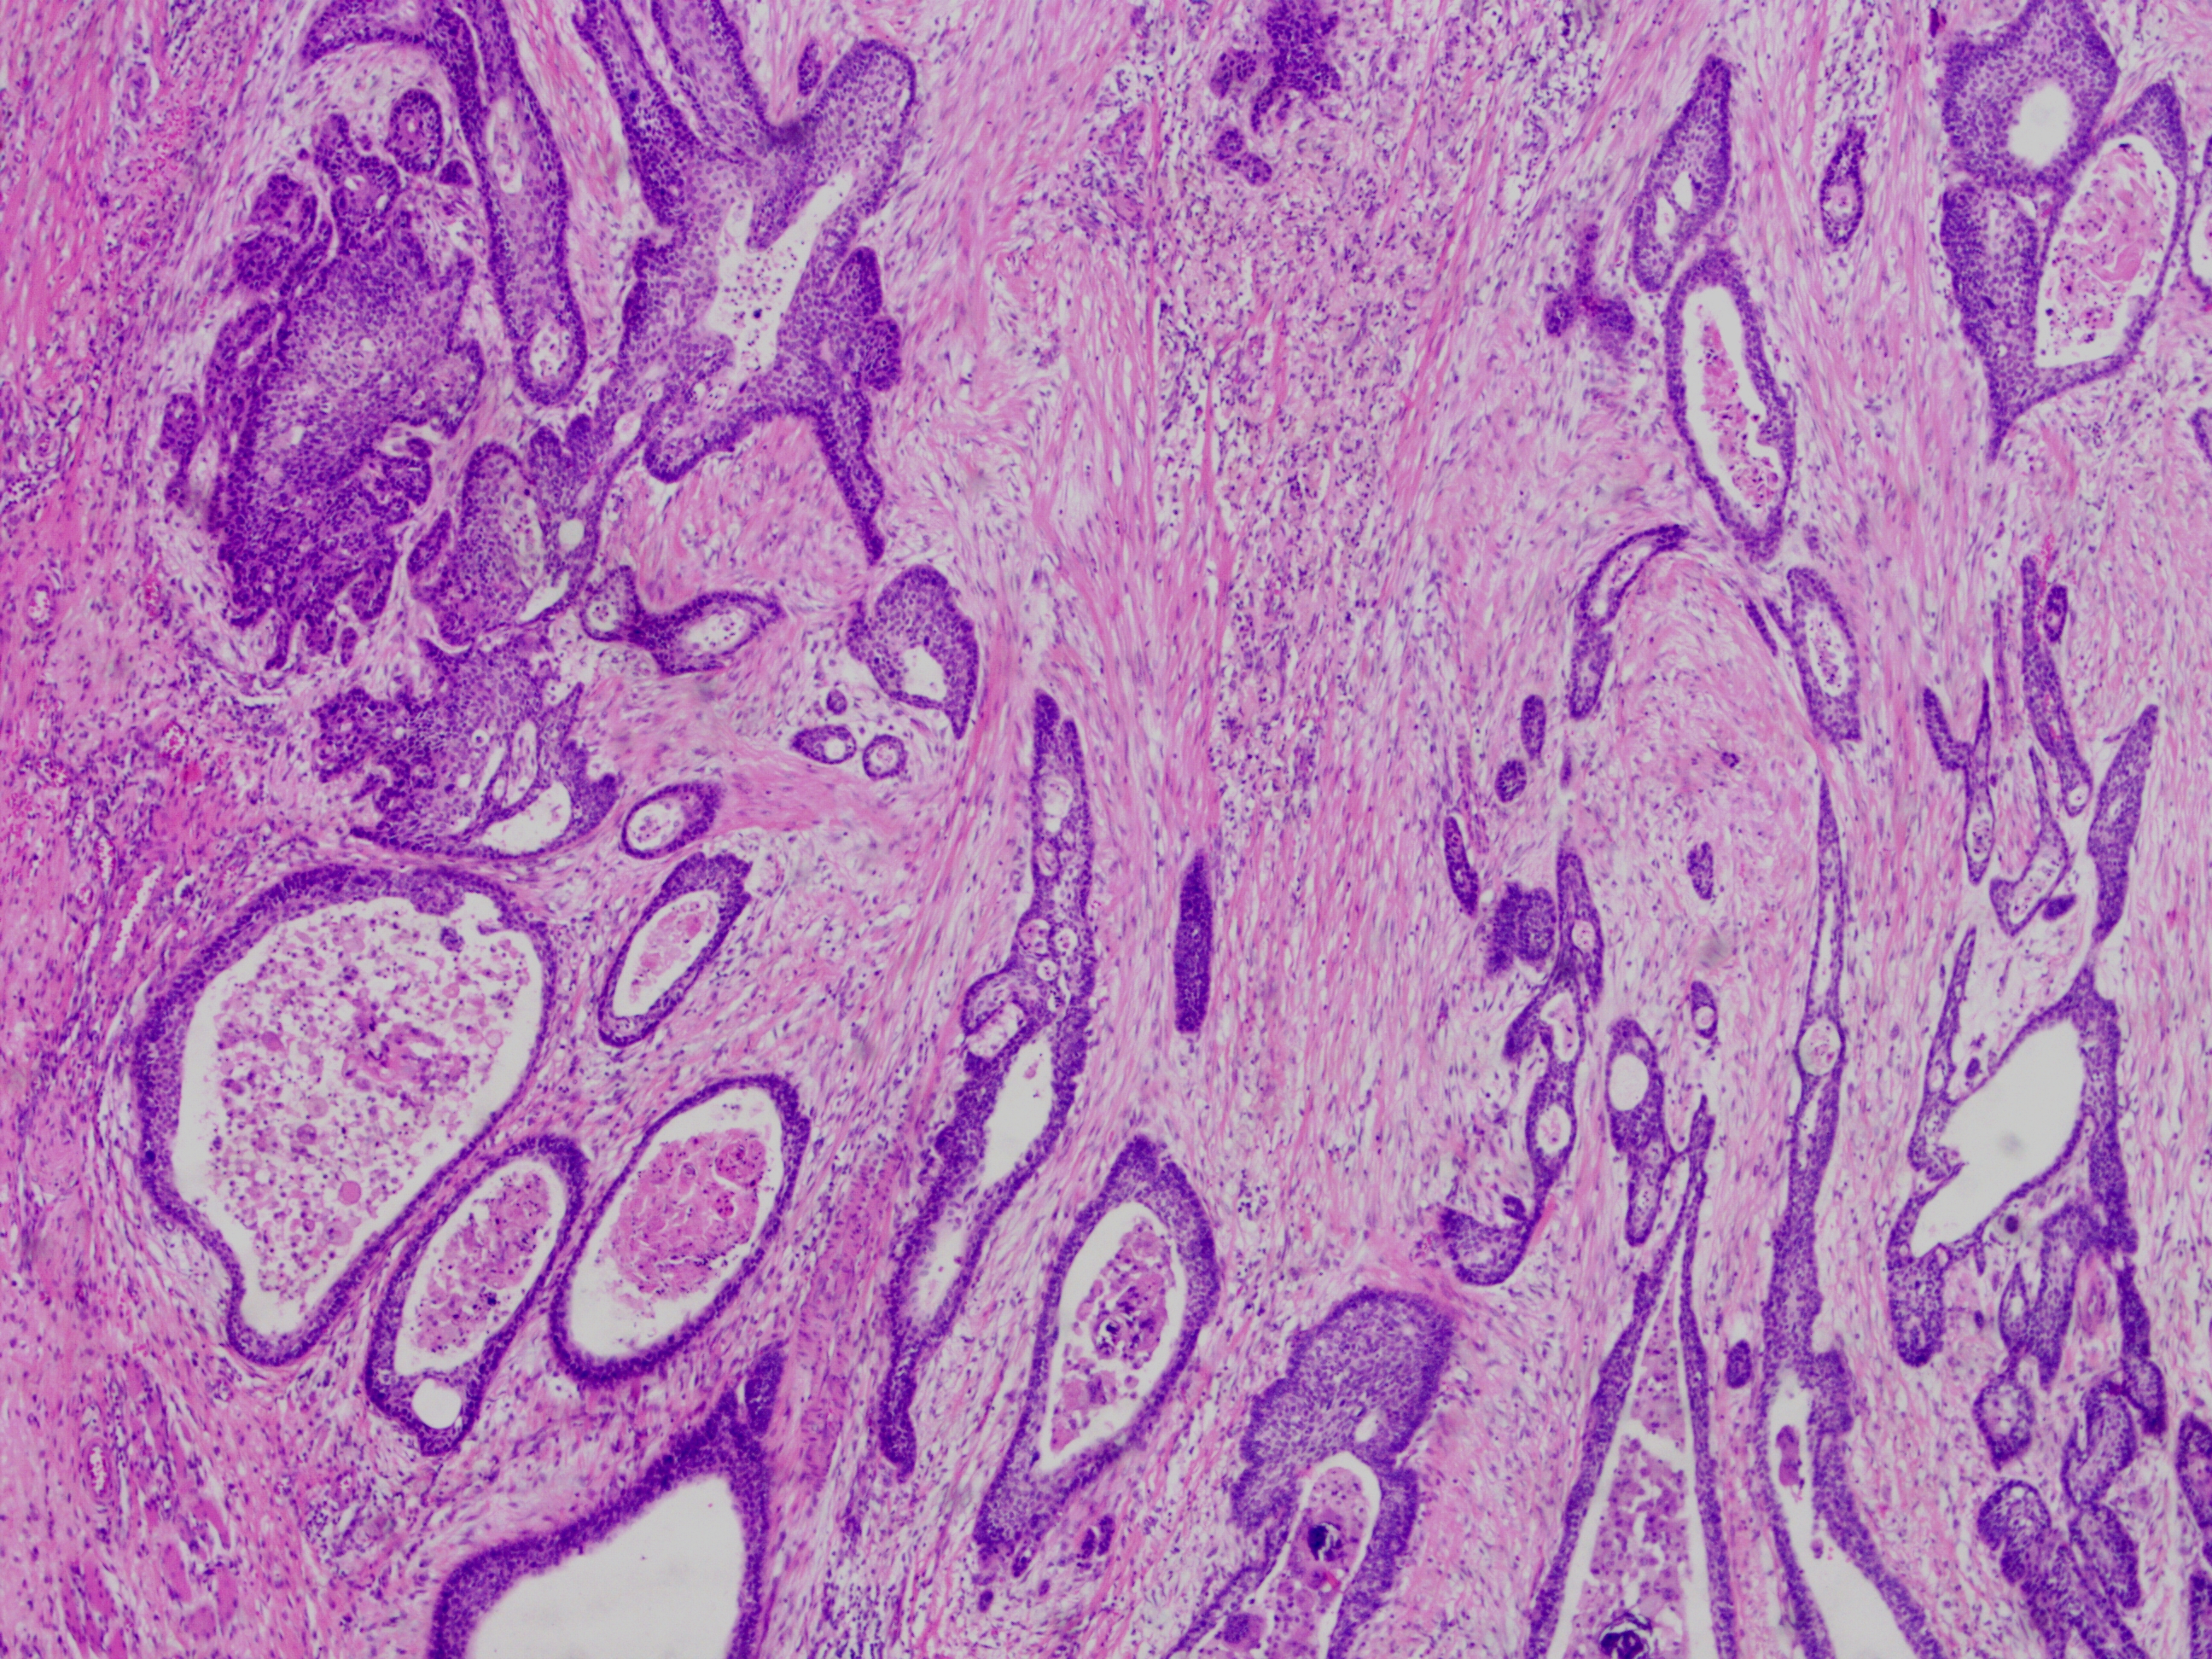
Above: 4× objective.
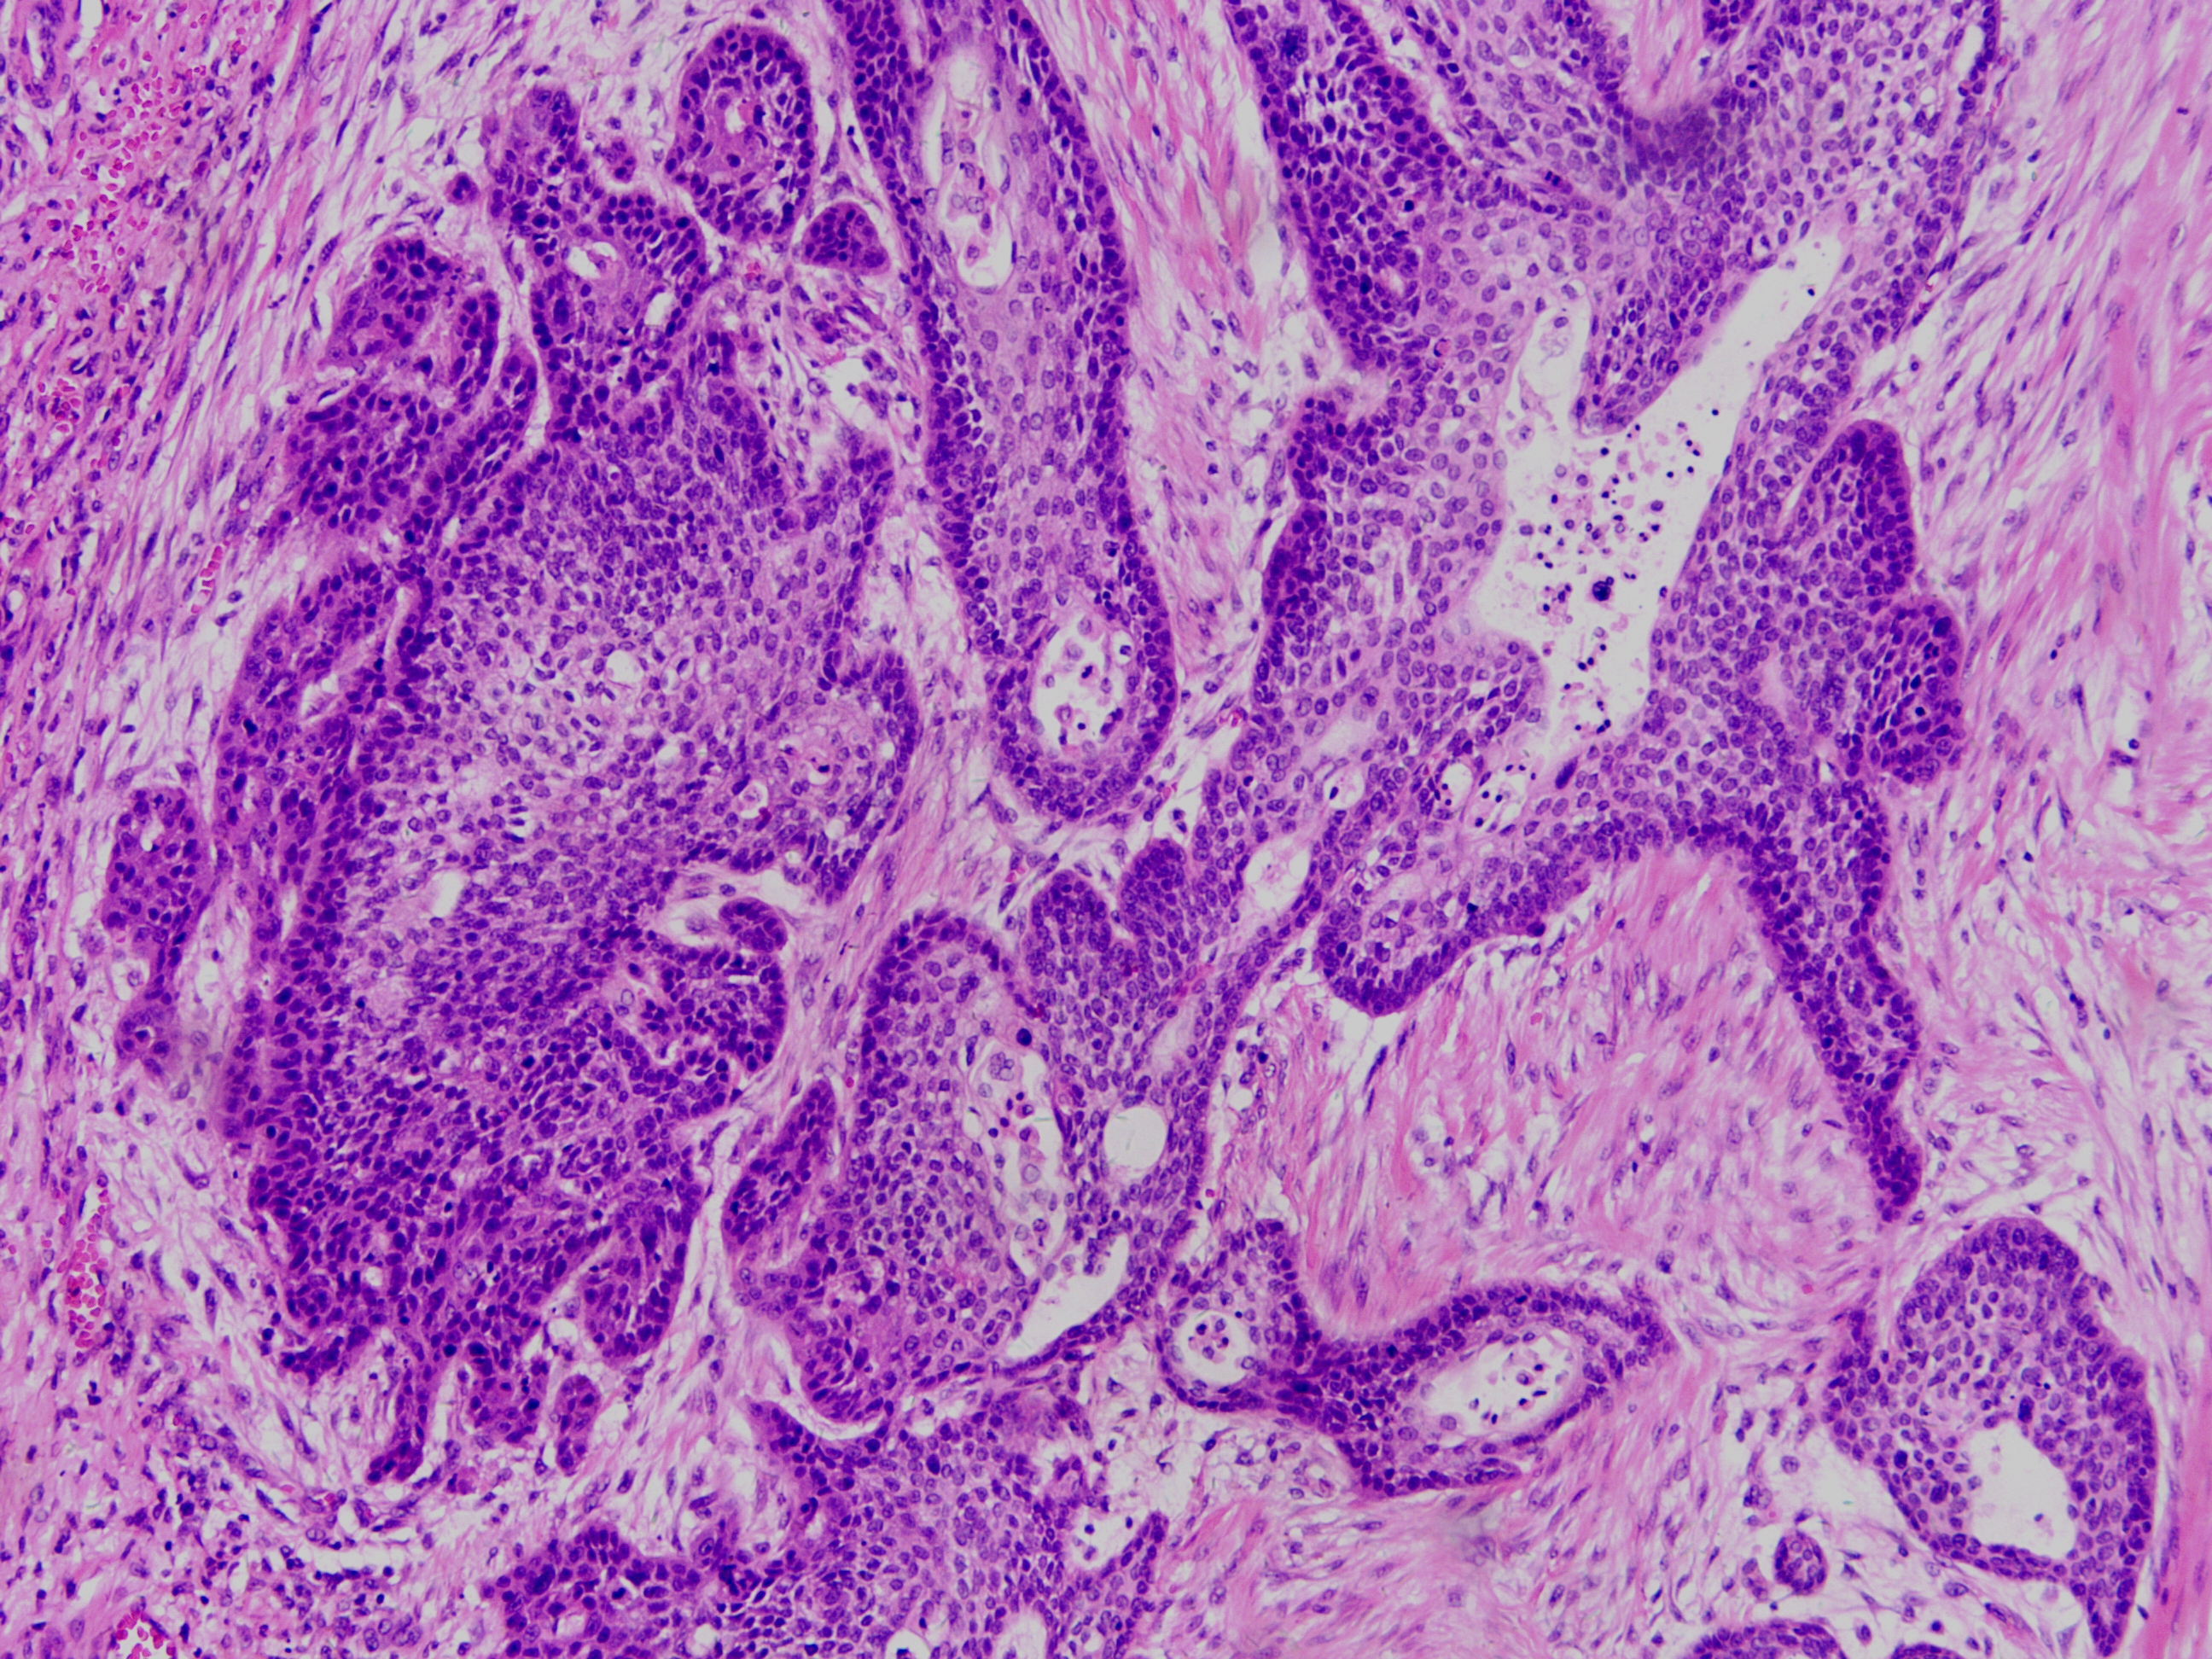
Above: 10× objective.
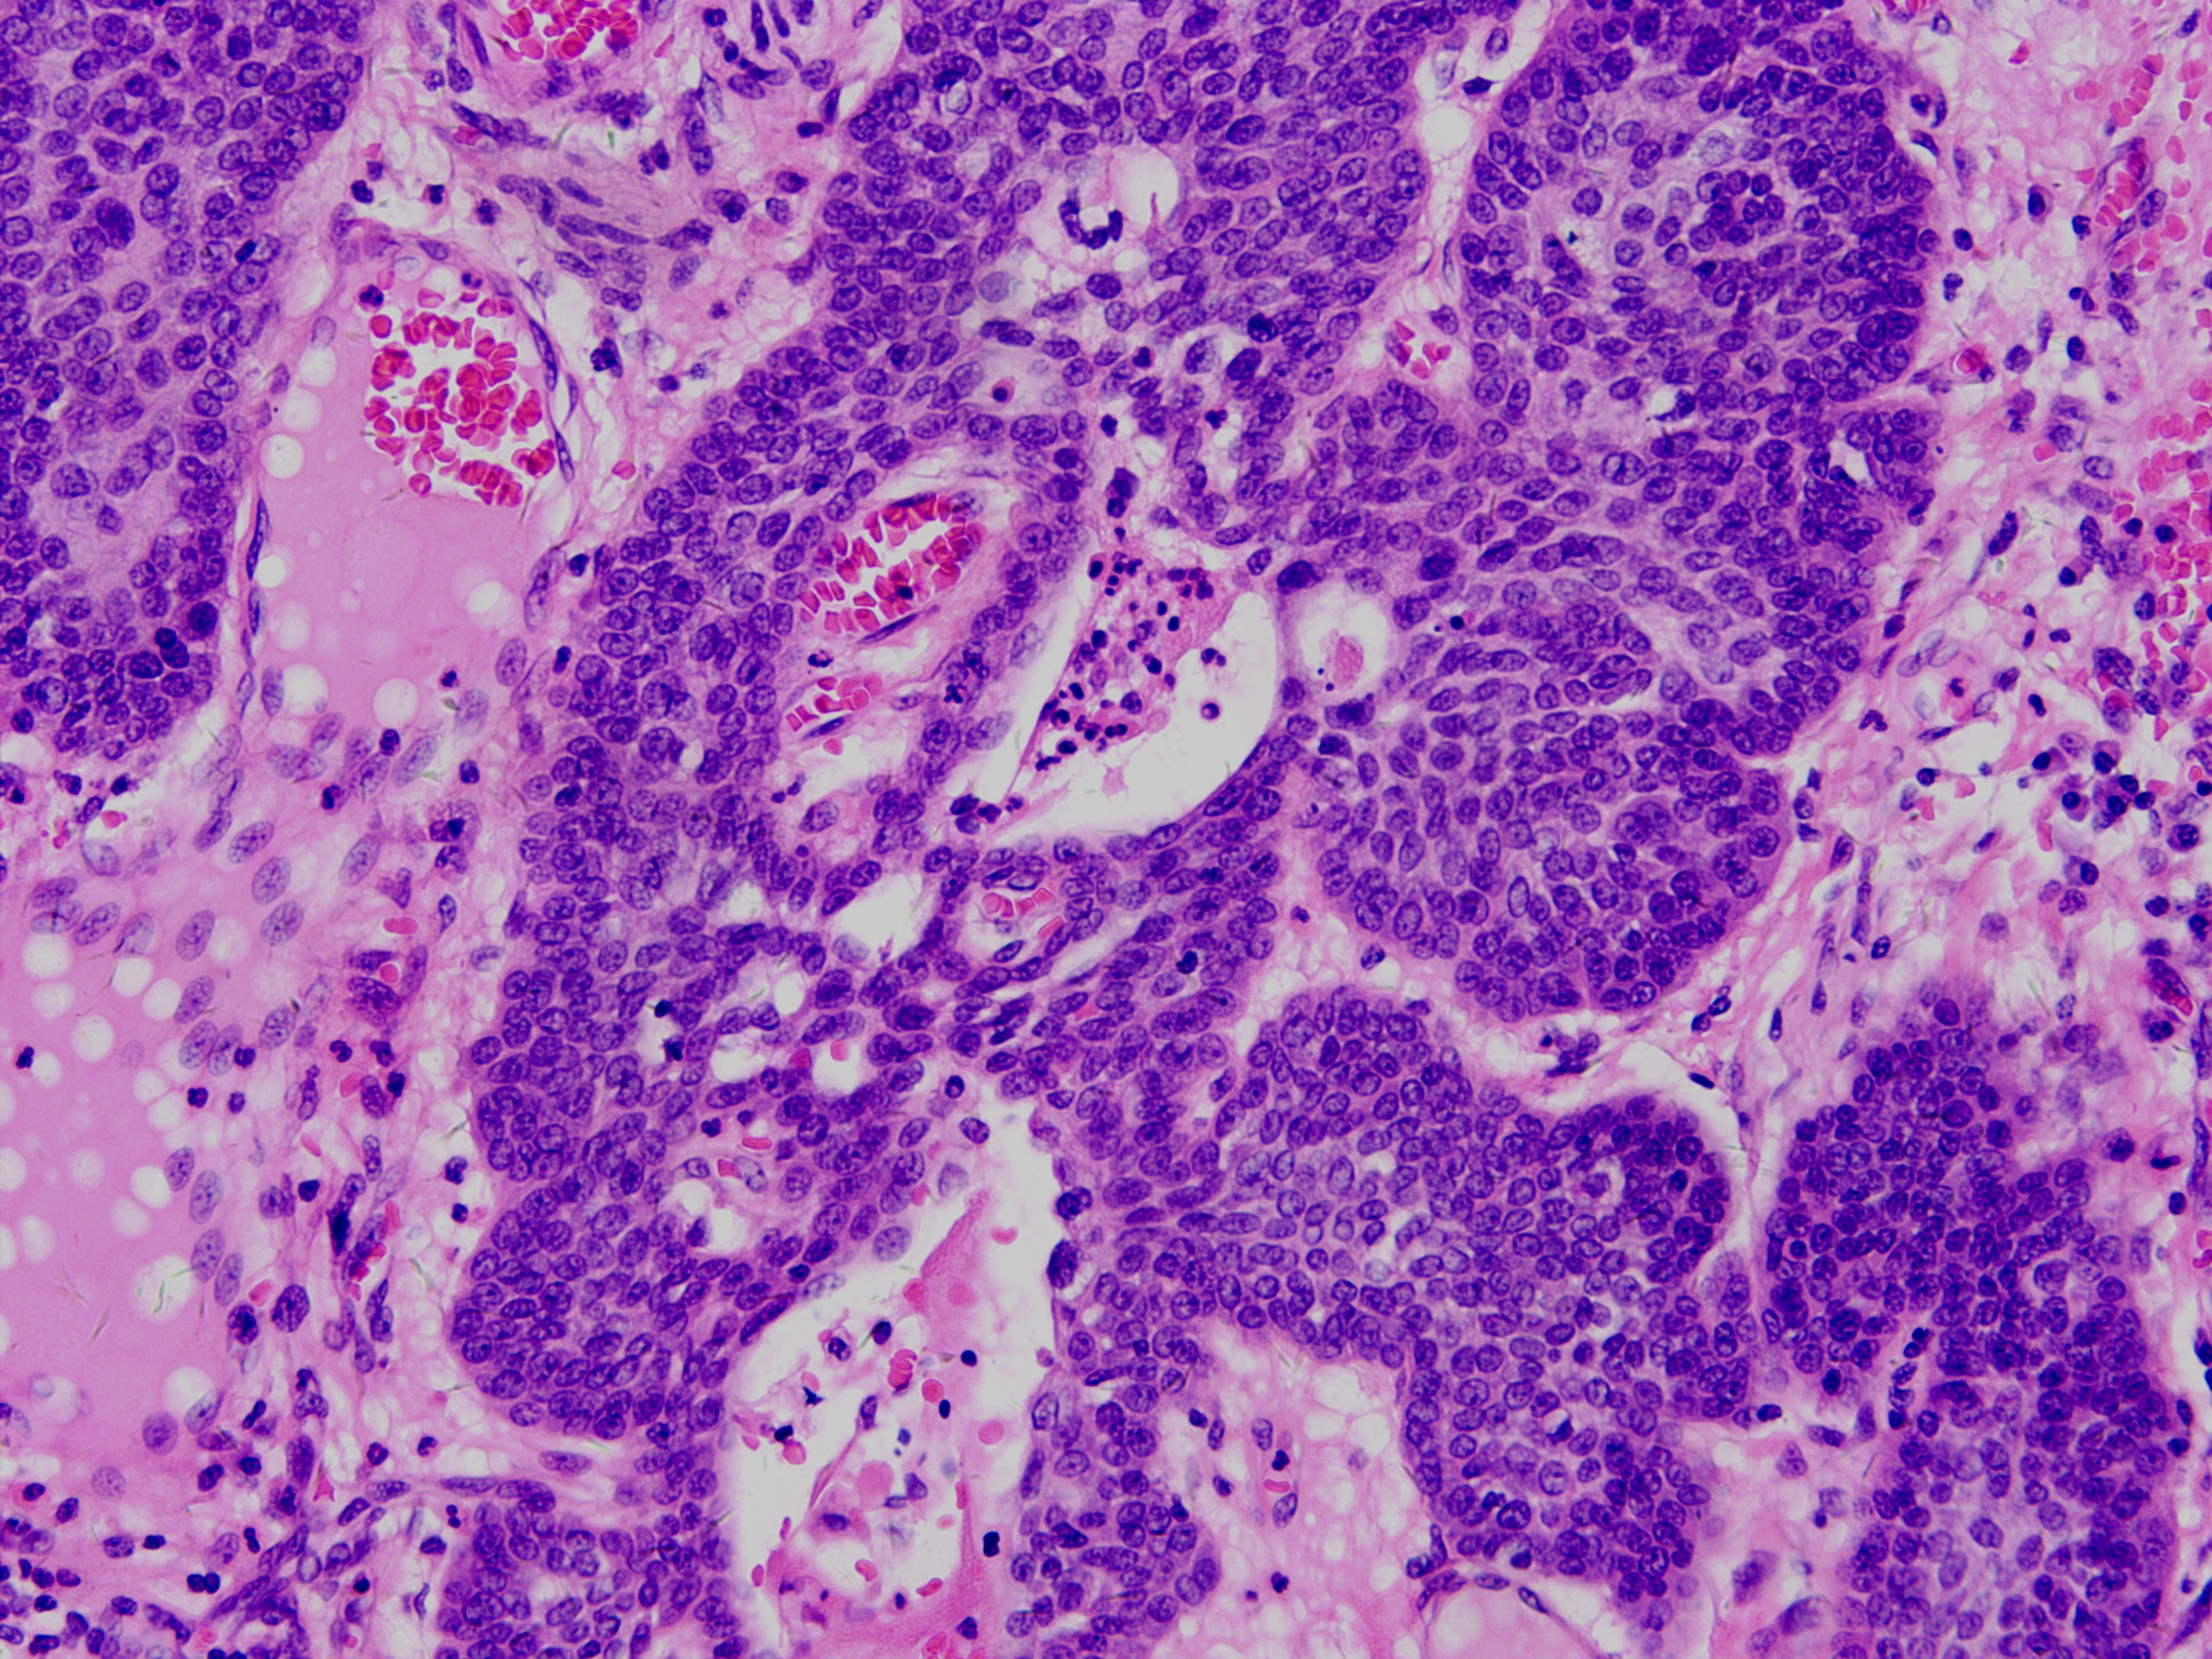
H&E section from the gingiva or jaw showing the center of the lesion.
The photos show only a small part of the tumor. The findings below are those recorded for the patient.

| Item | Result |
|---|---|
| Diagnosis | oral squamous cell carcinoma |
| Histologic grade | moderately differentiated |
| Perineural invasion | none recorded |
| Vascular invasion | none recorded |
| Regional lymph node metastasis | none recorded |
| Resection margin | clear of tumor |